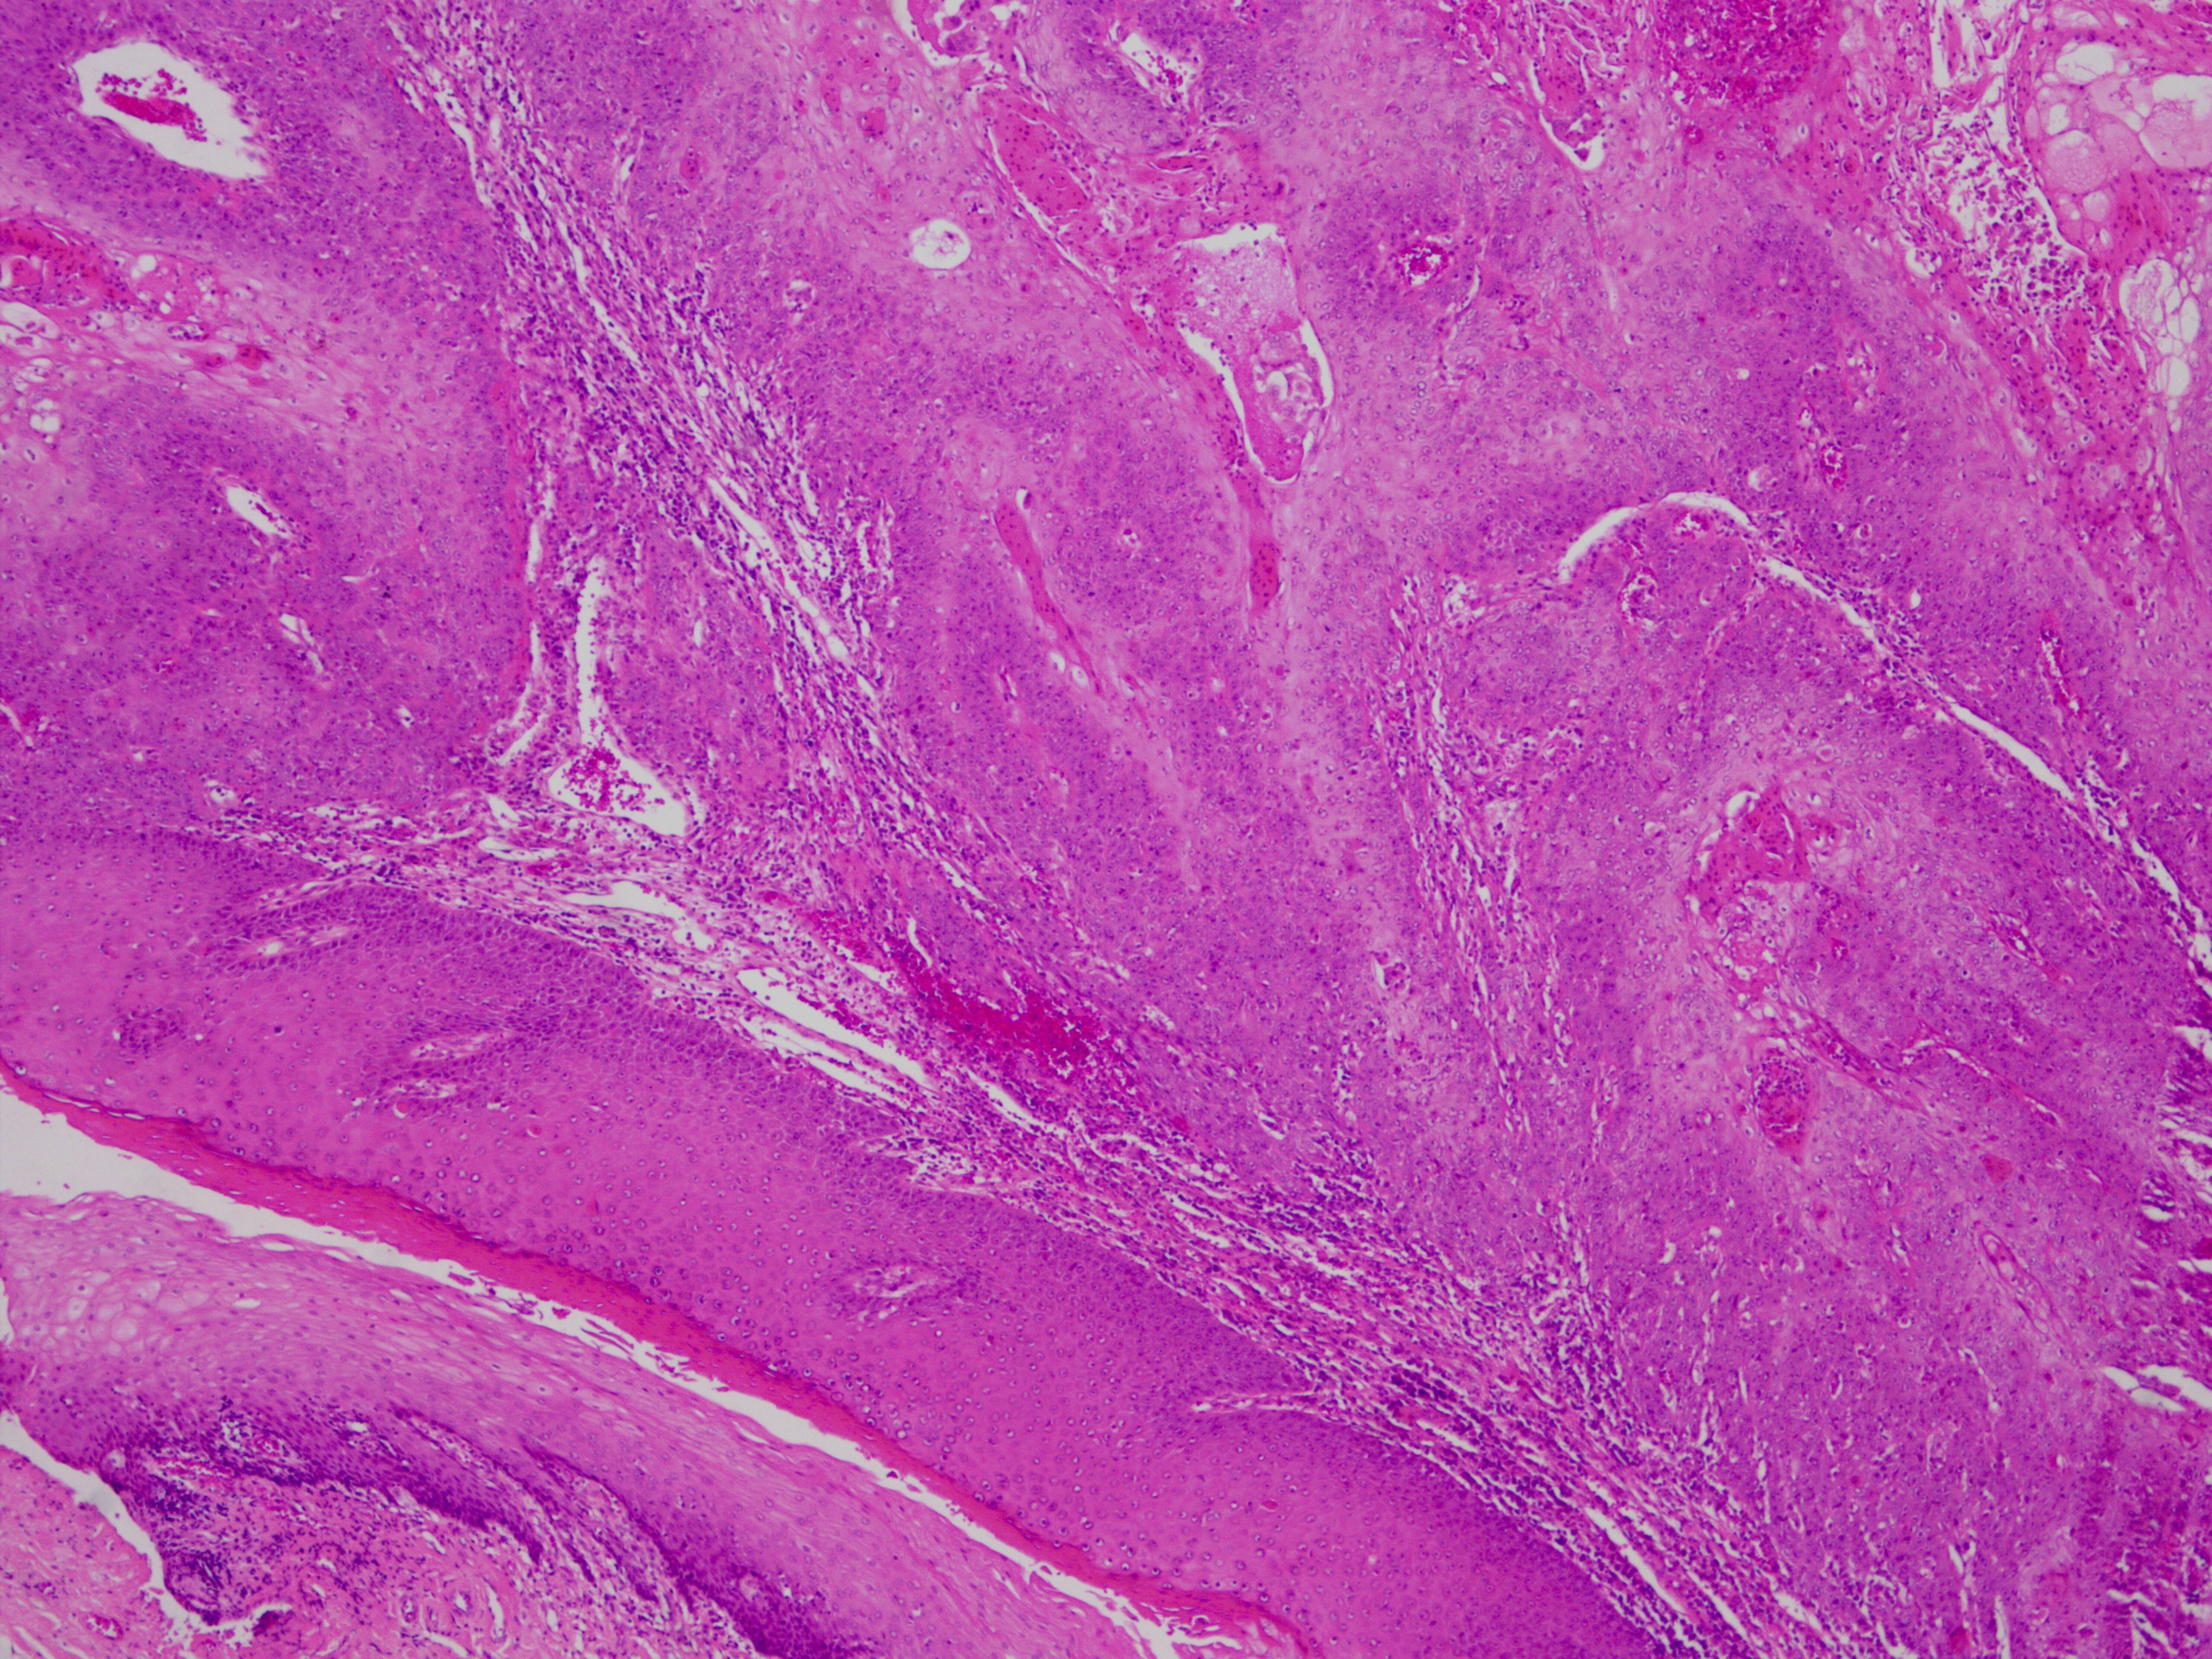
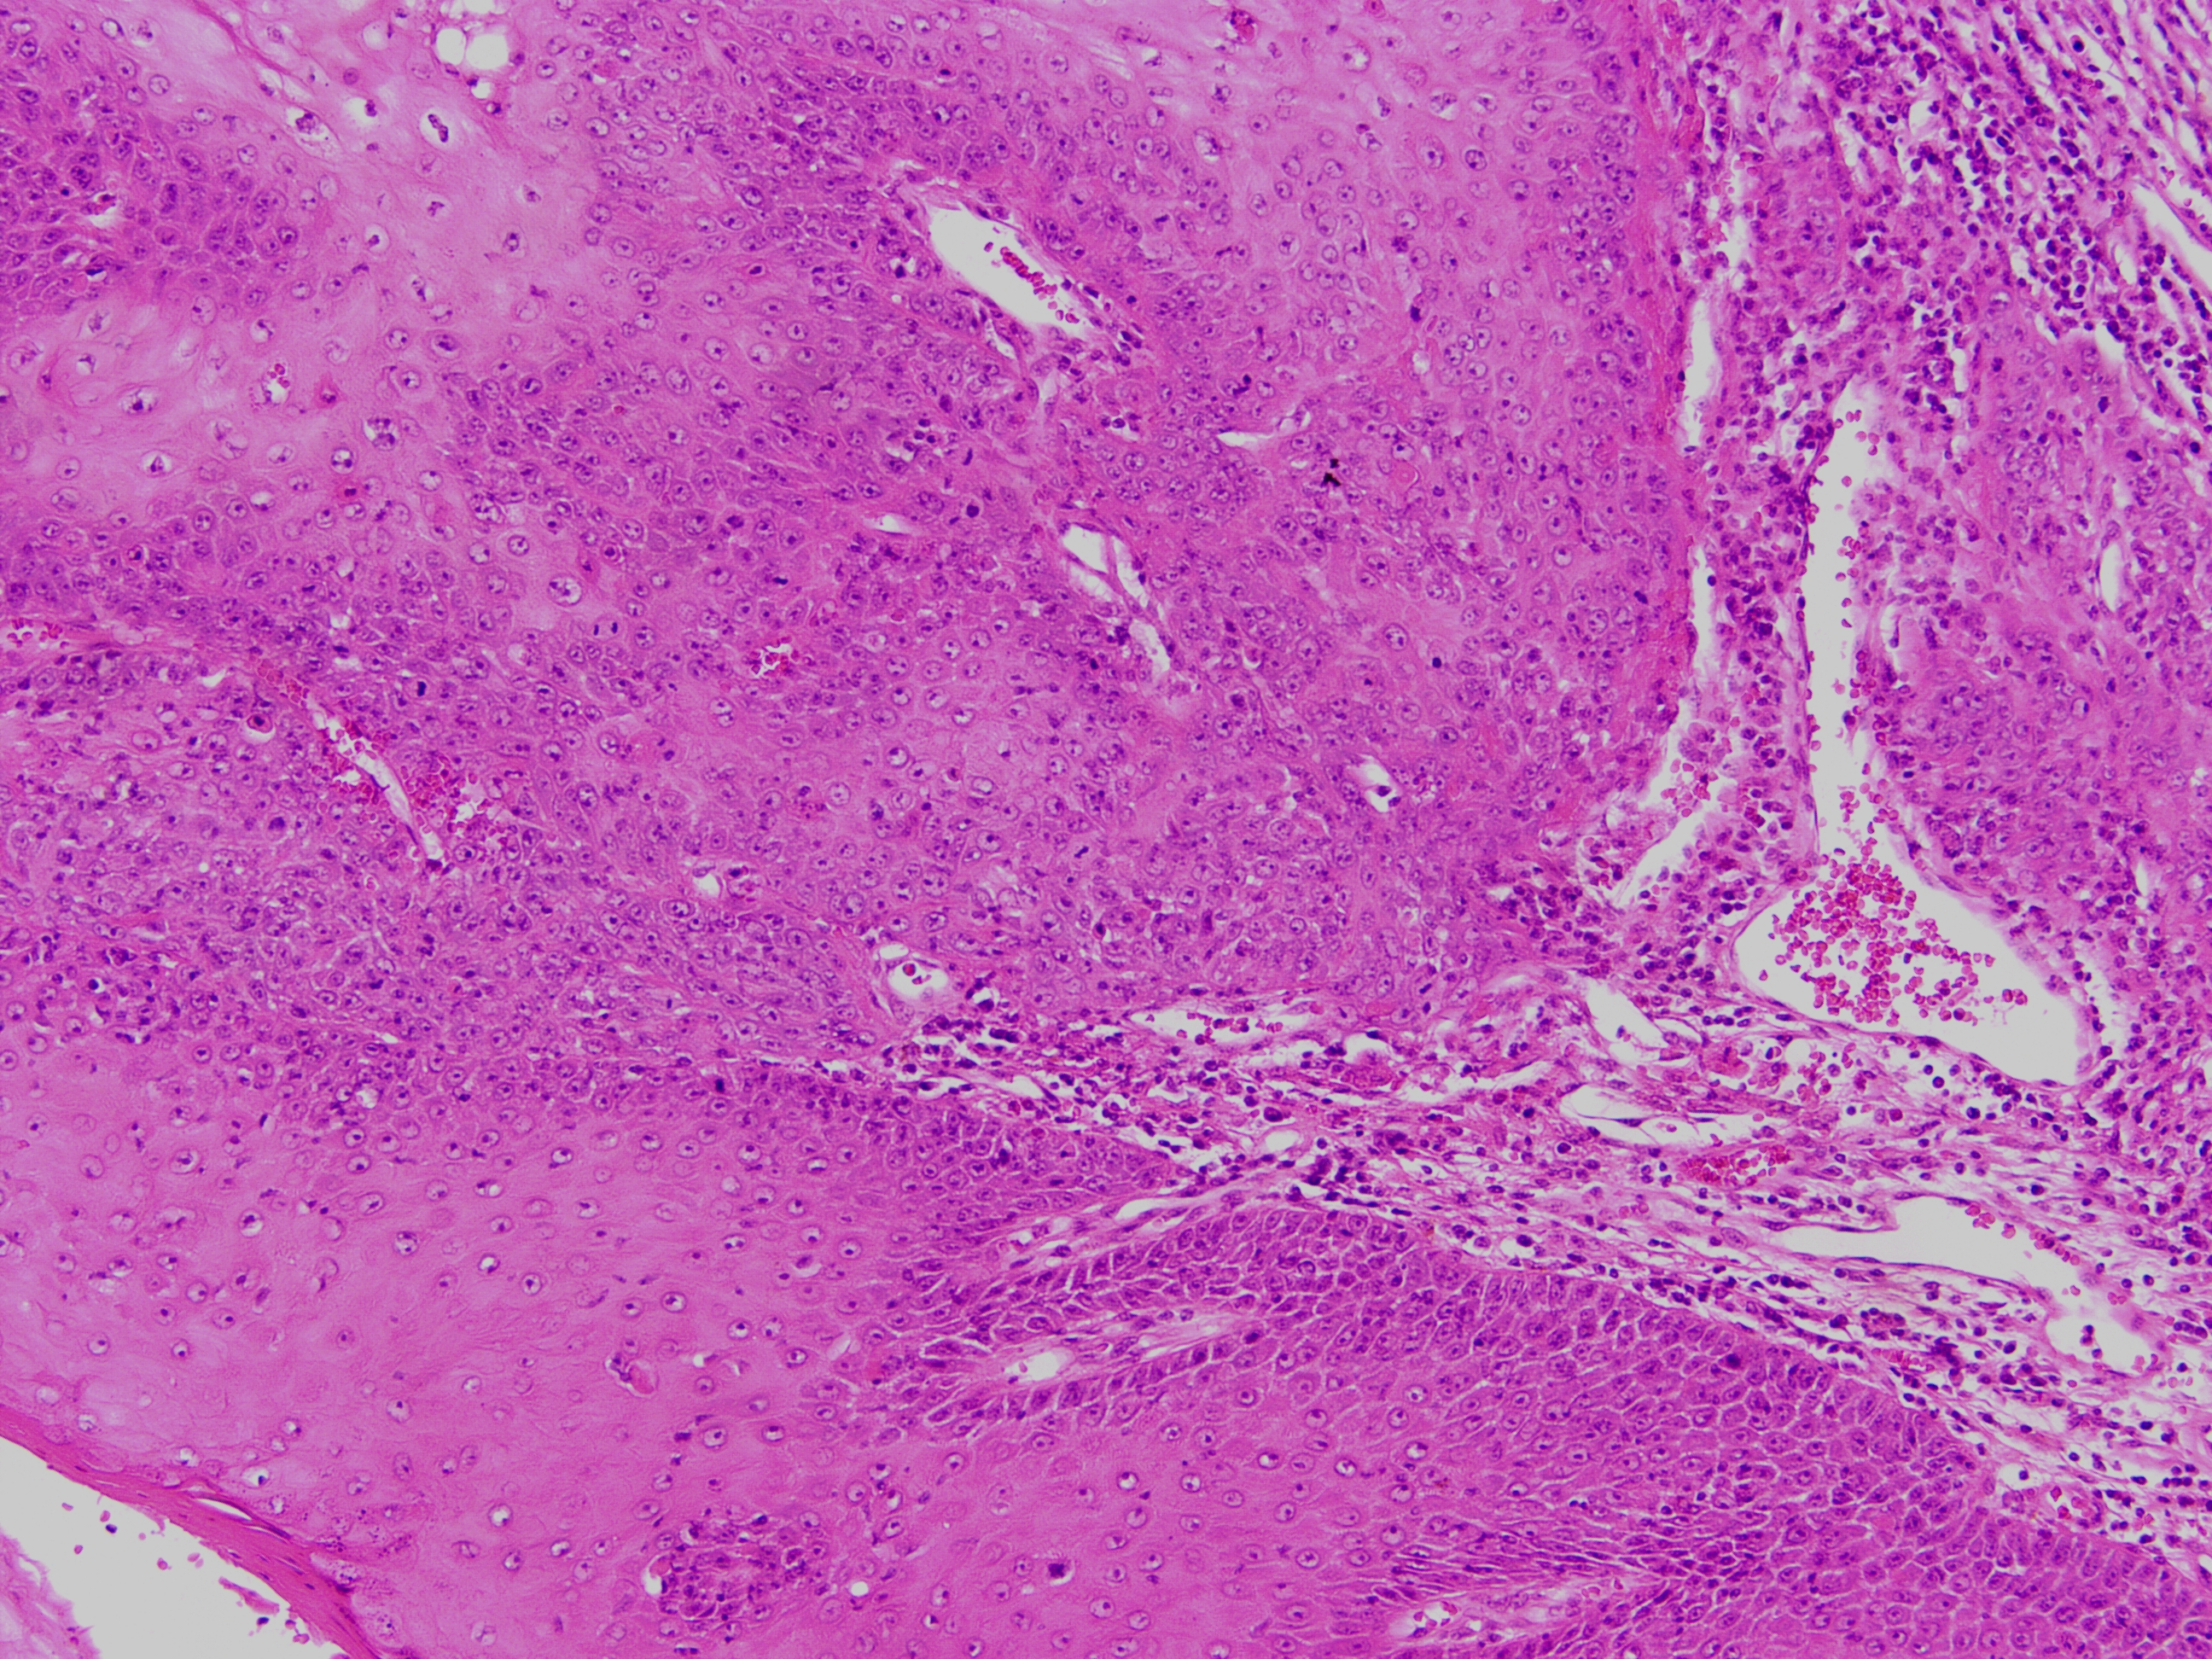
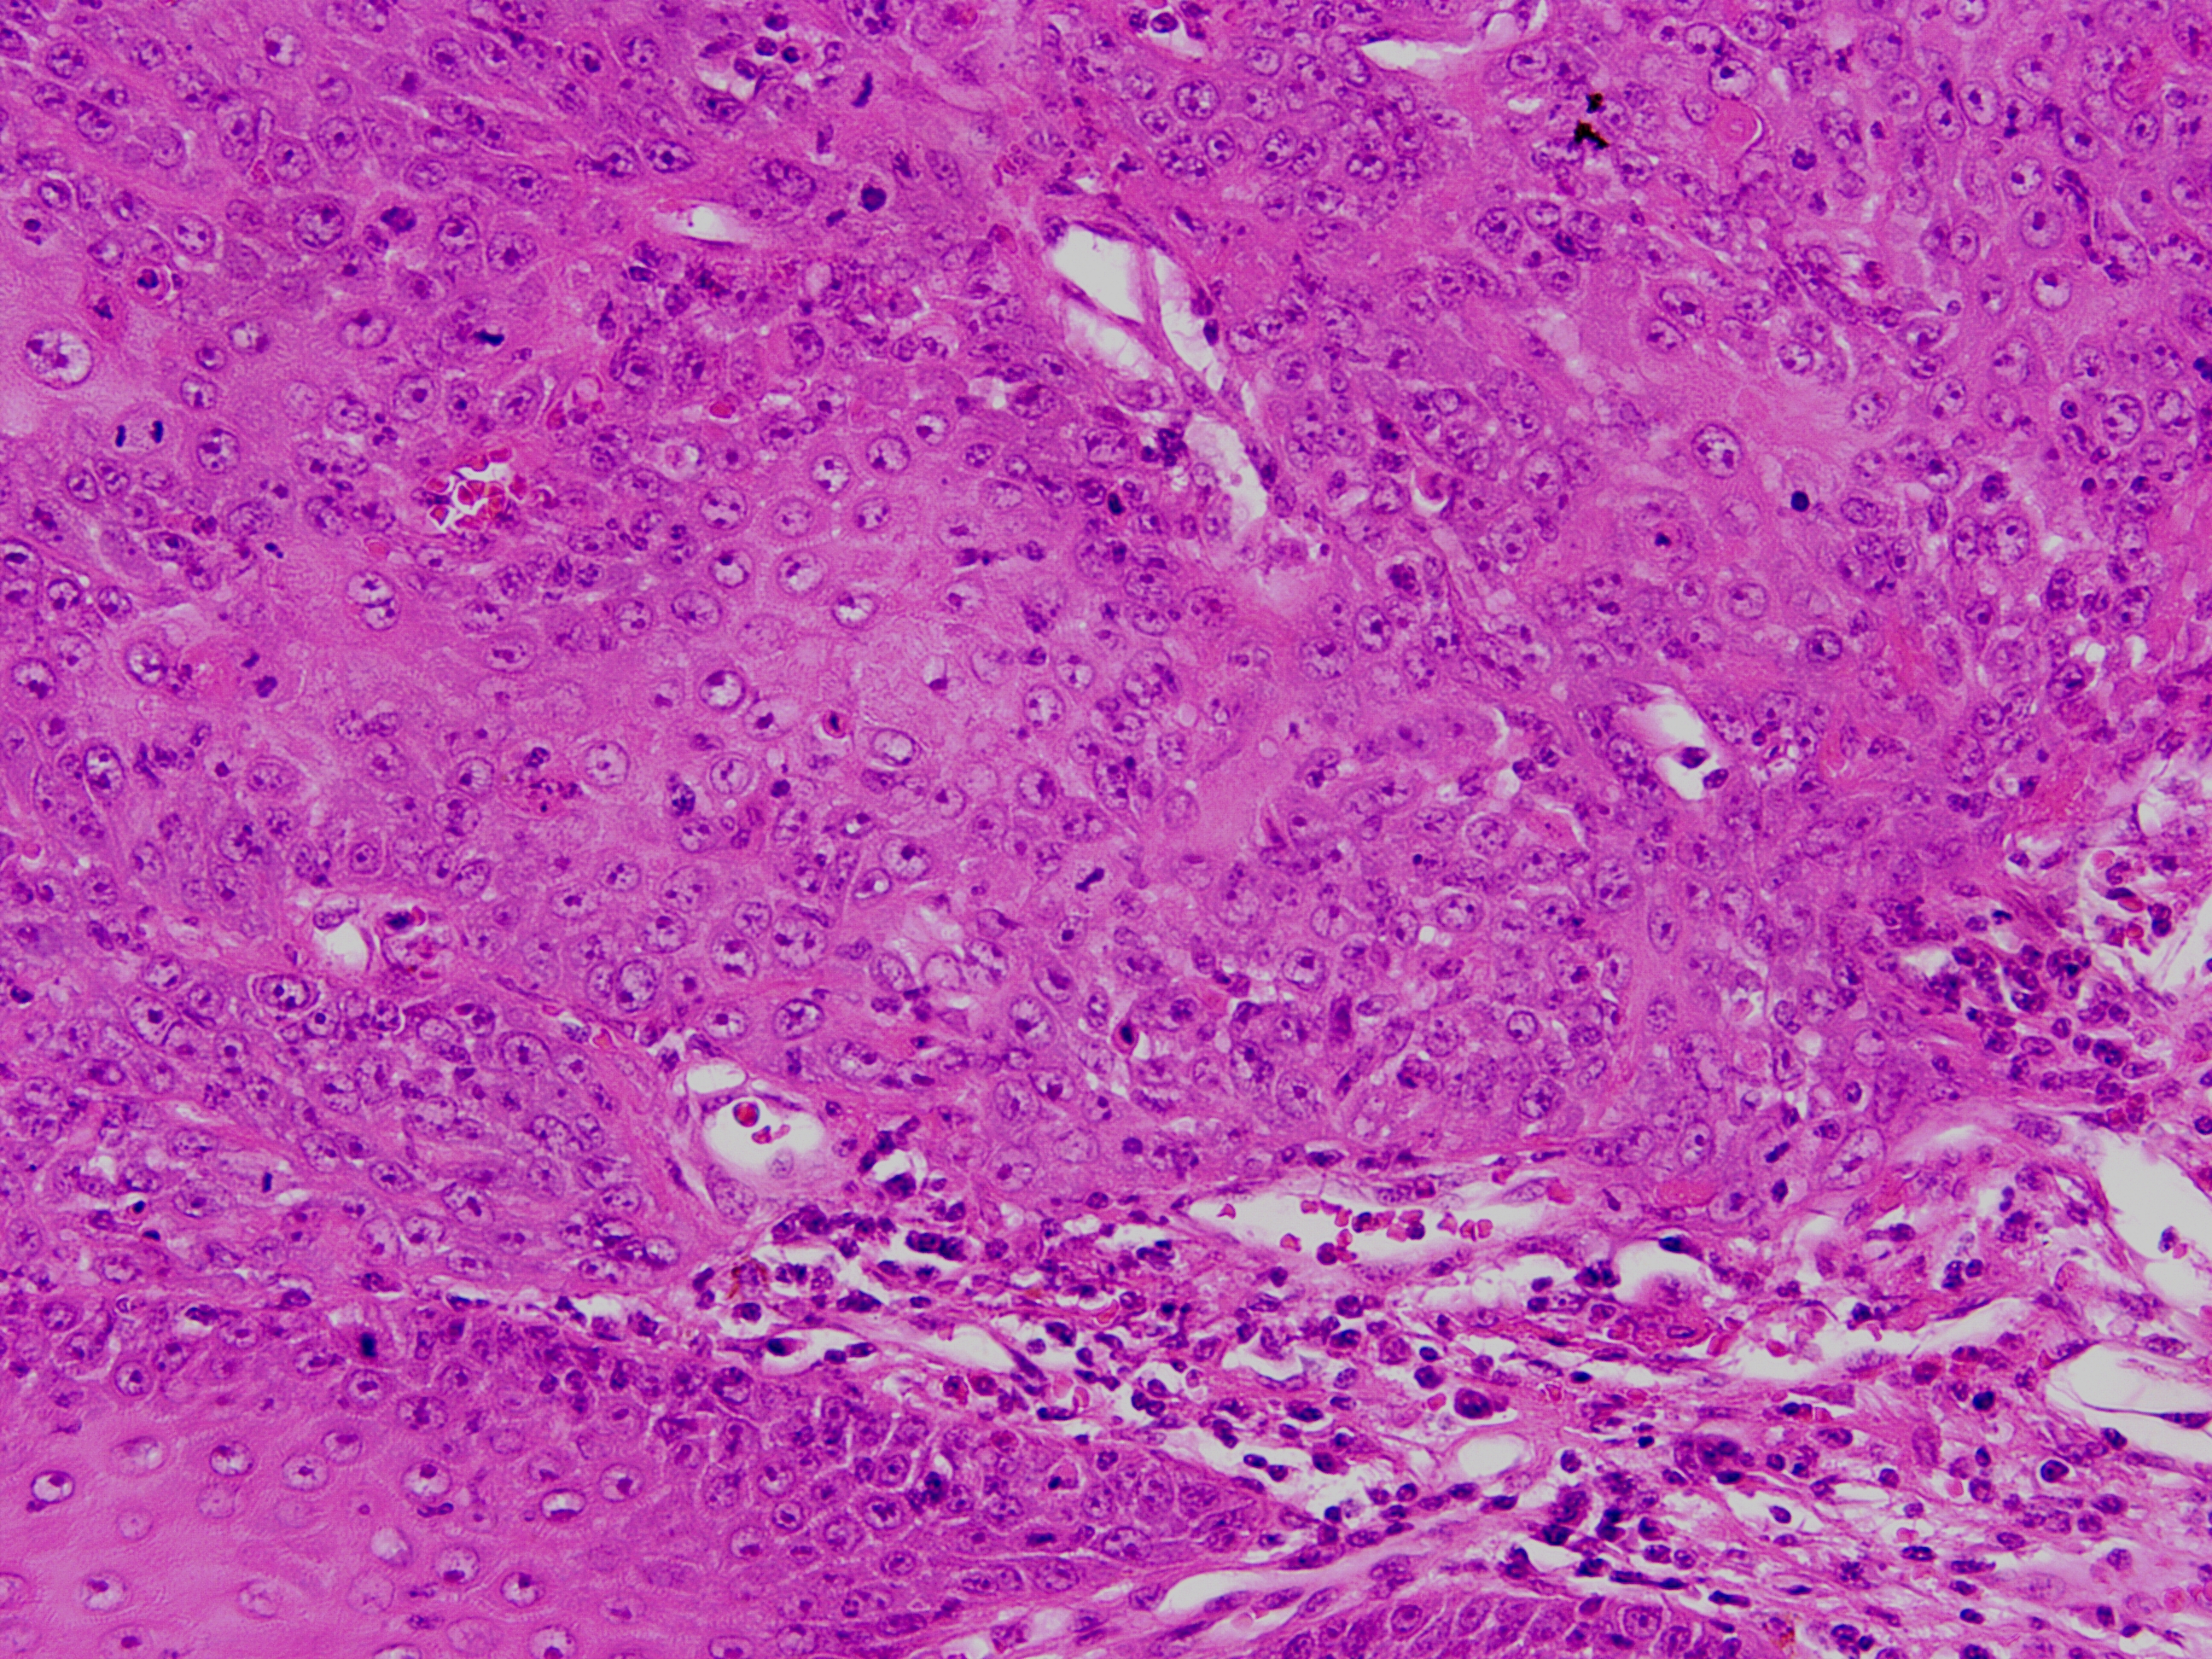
H&E section from the gingiva or jaw showing the lesion with objectives of 4×, 10× and 20×, in that order.
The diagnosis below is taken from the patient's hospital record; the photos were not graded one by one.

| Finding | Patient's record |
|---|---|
| Diagnosis | oral squamous cell carcinoma |
| Differentiation | moderately differentiated |